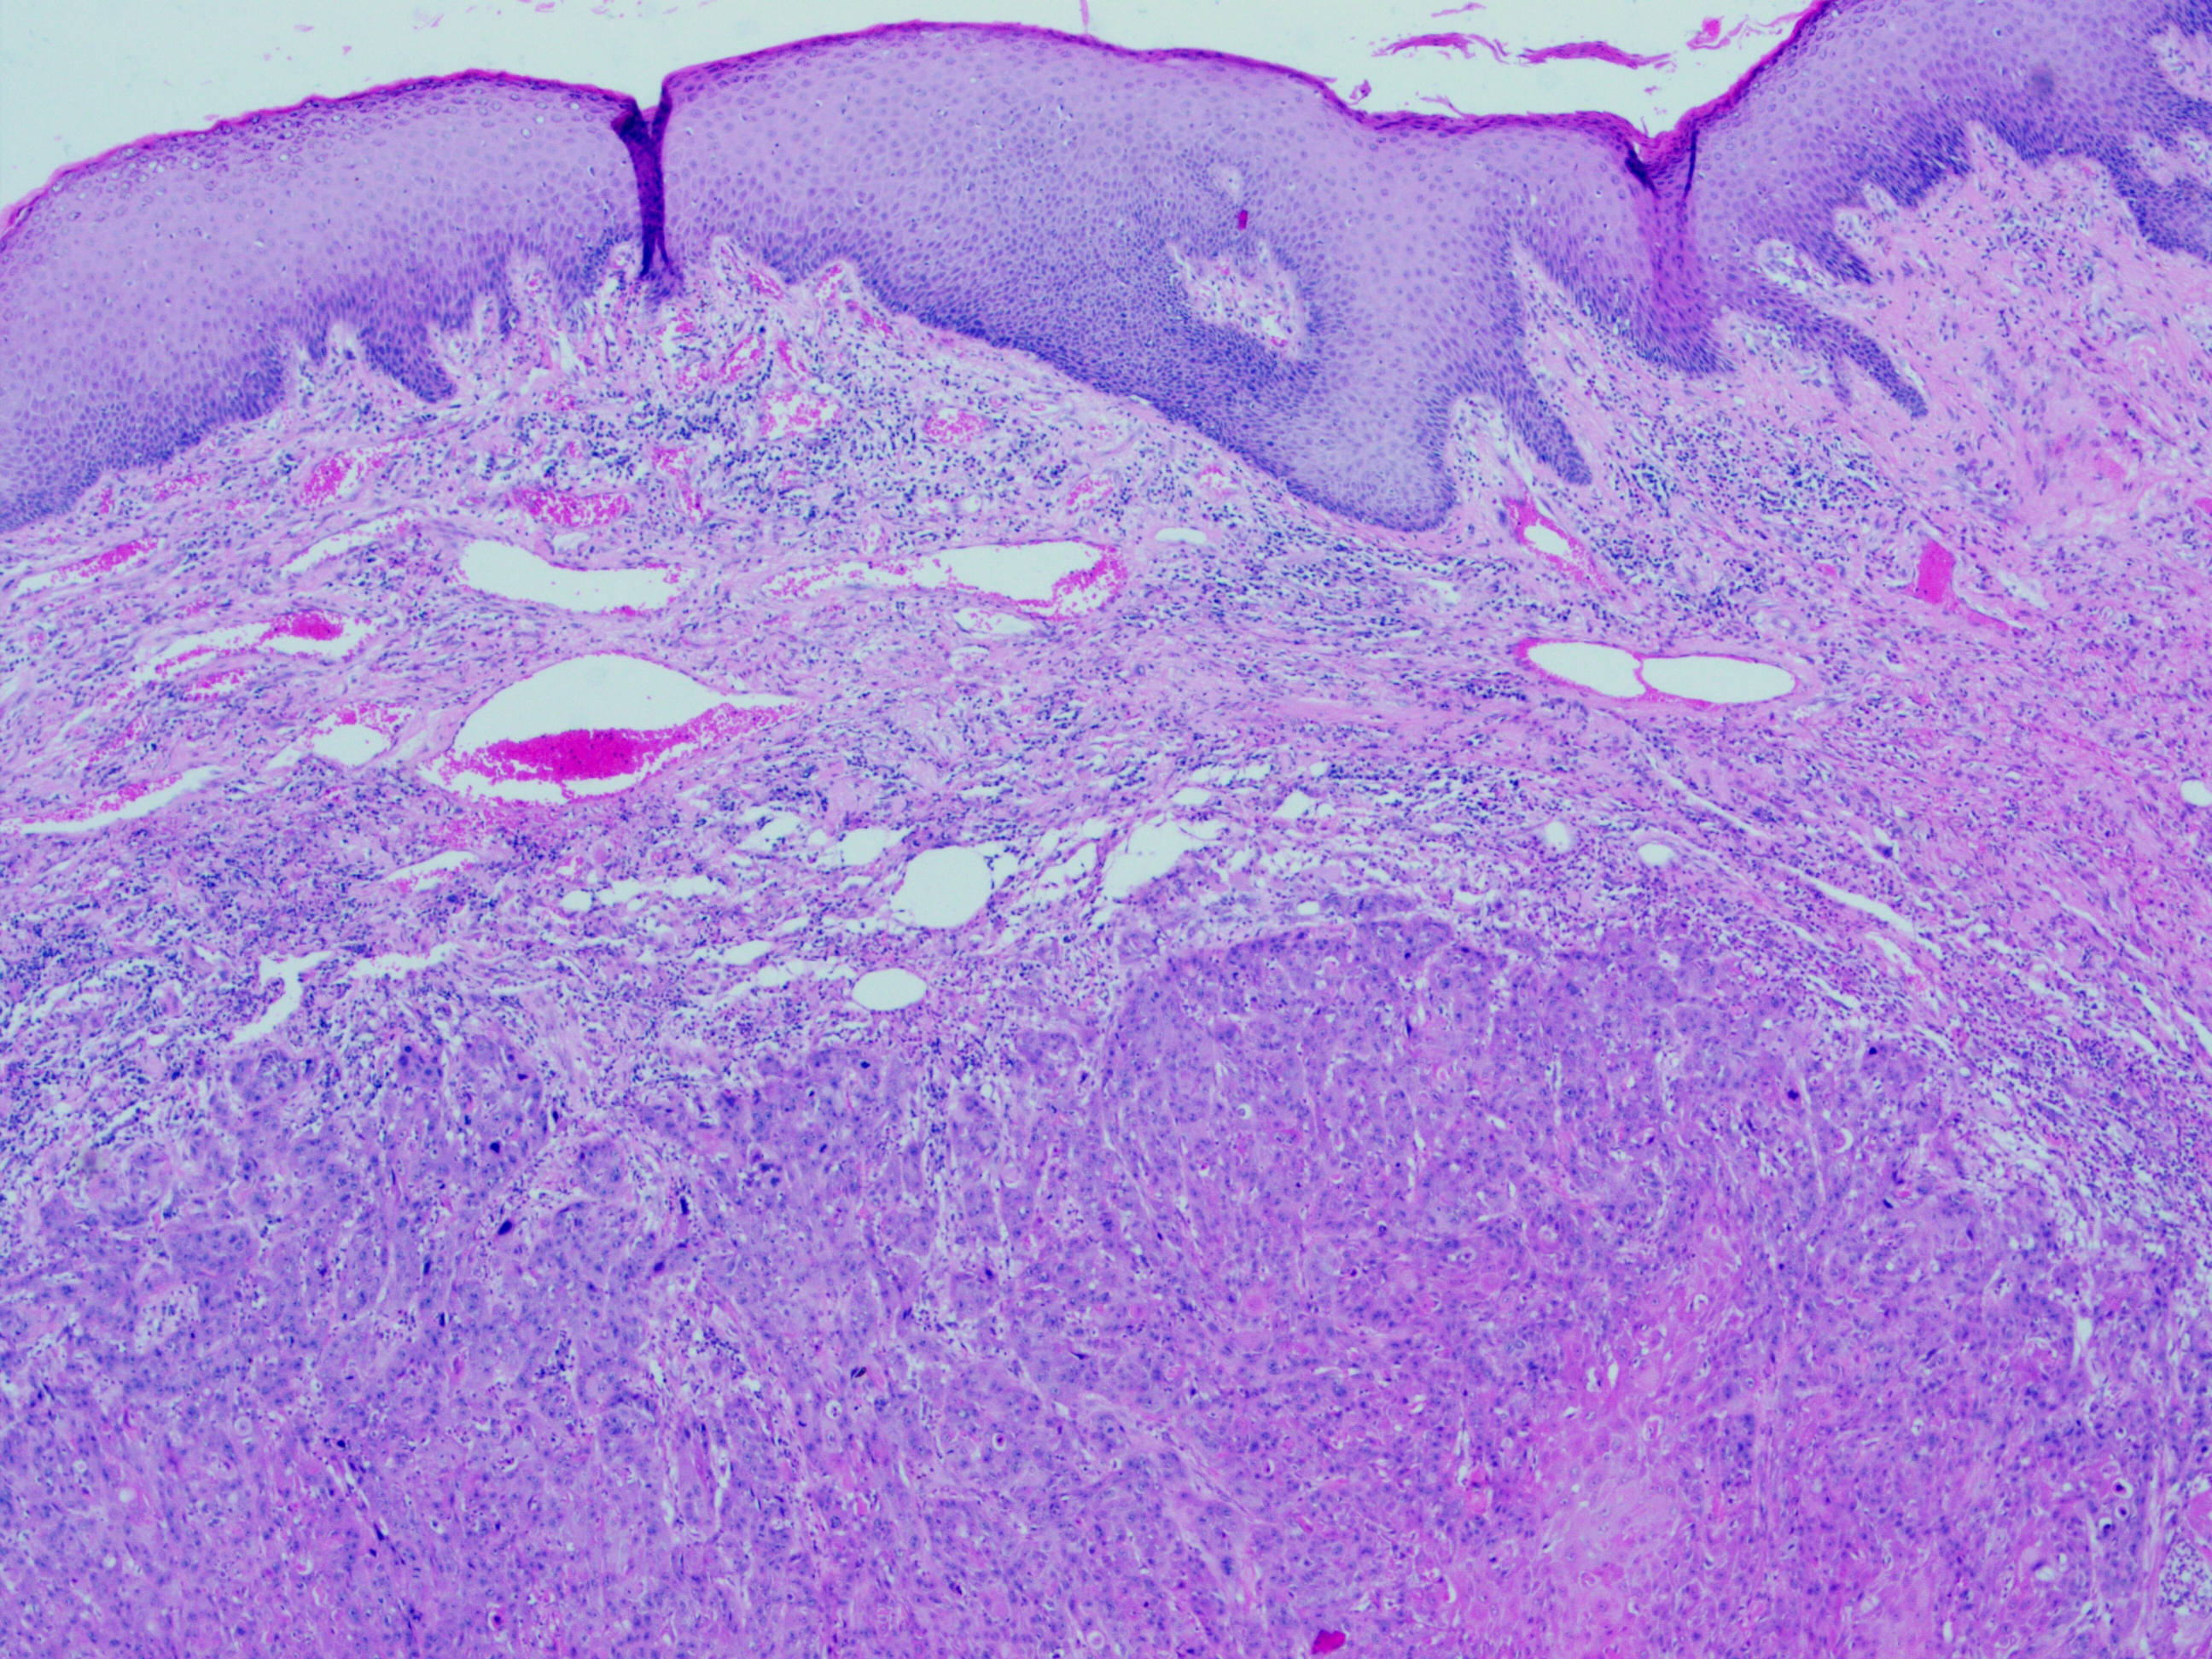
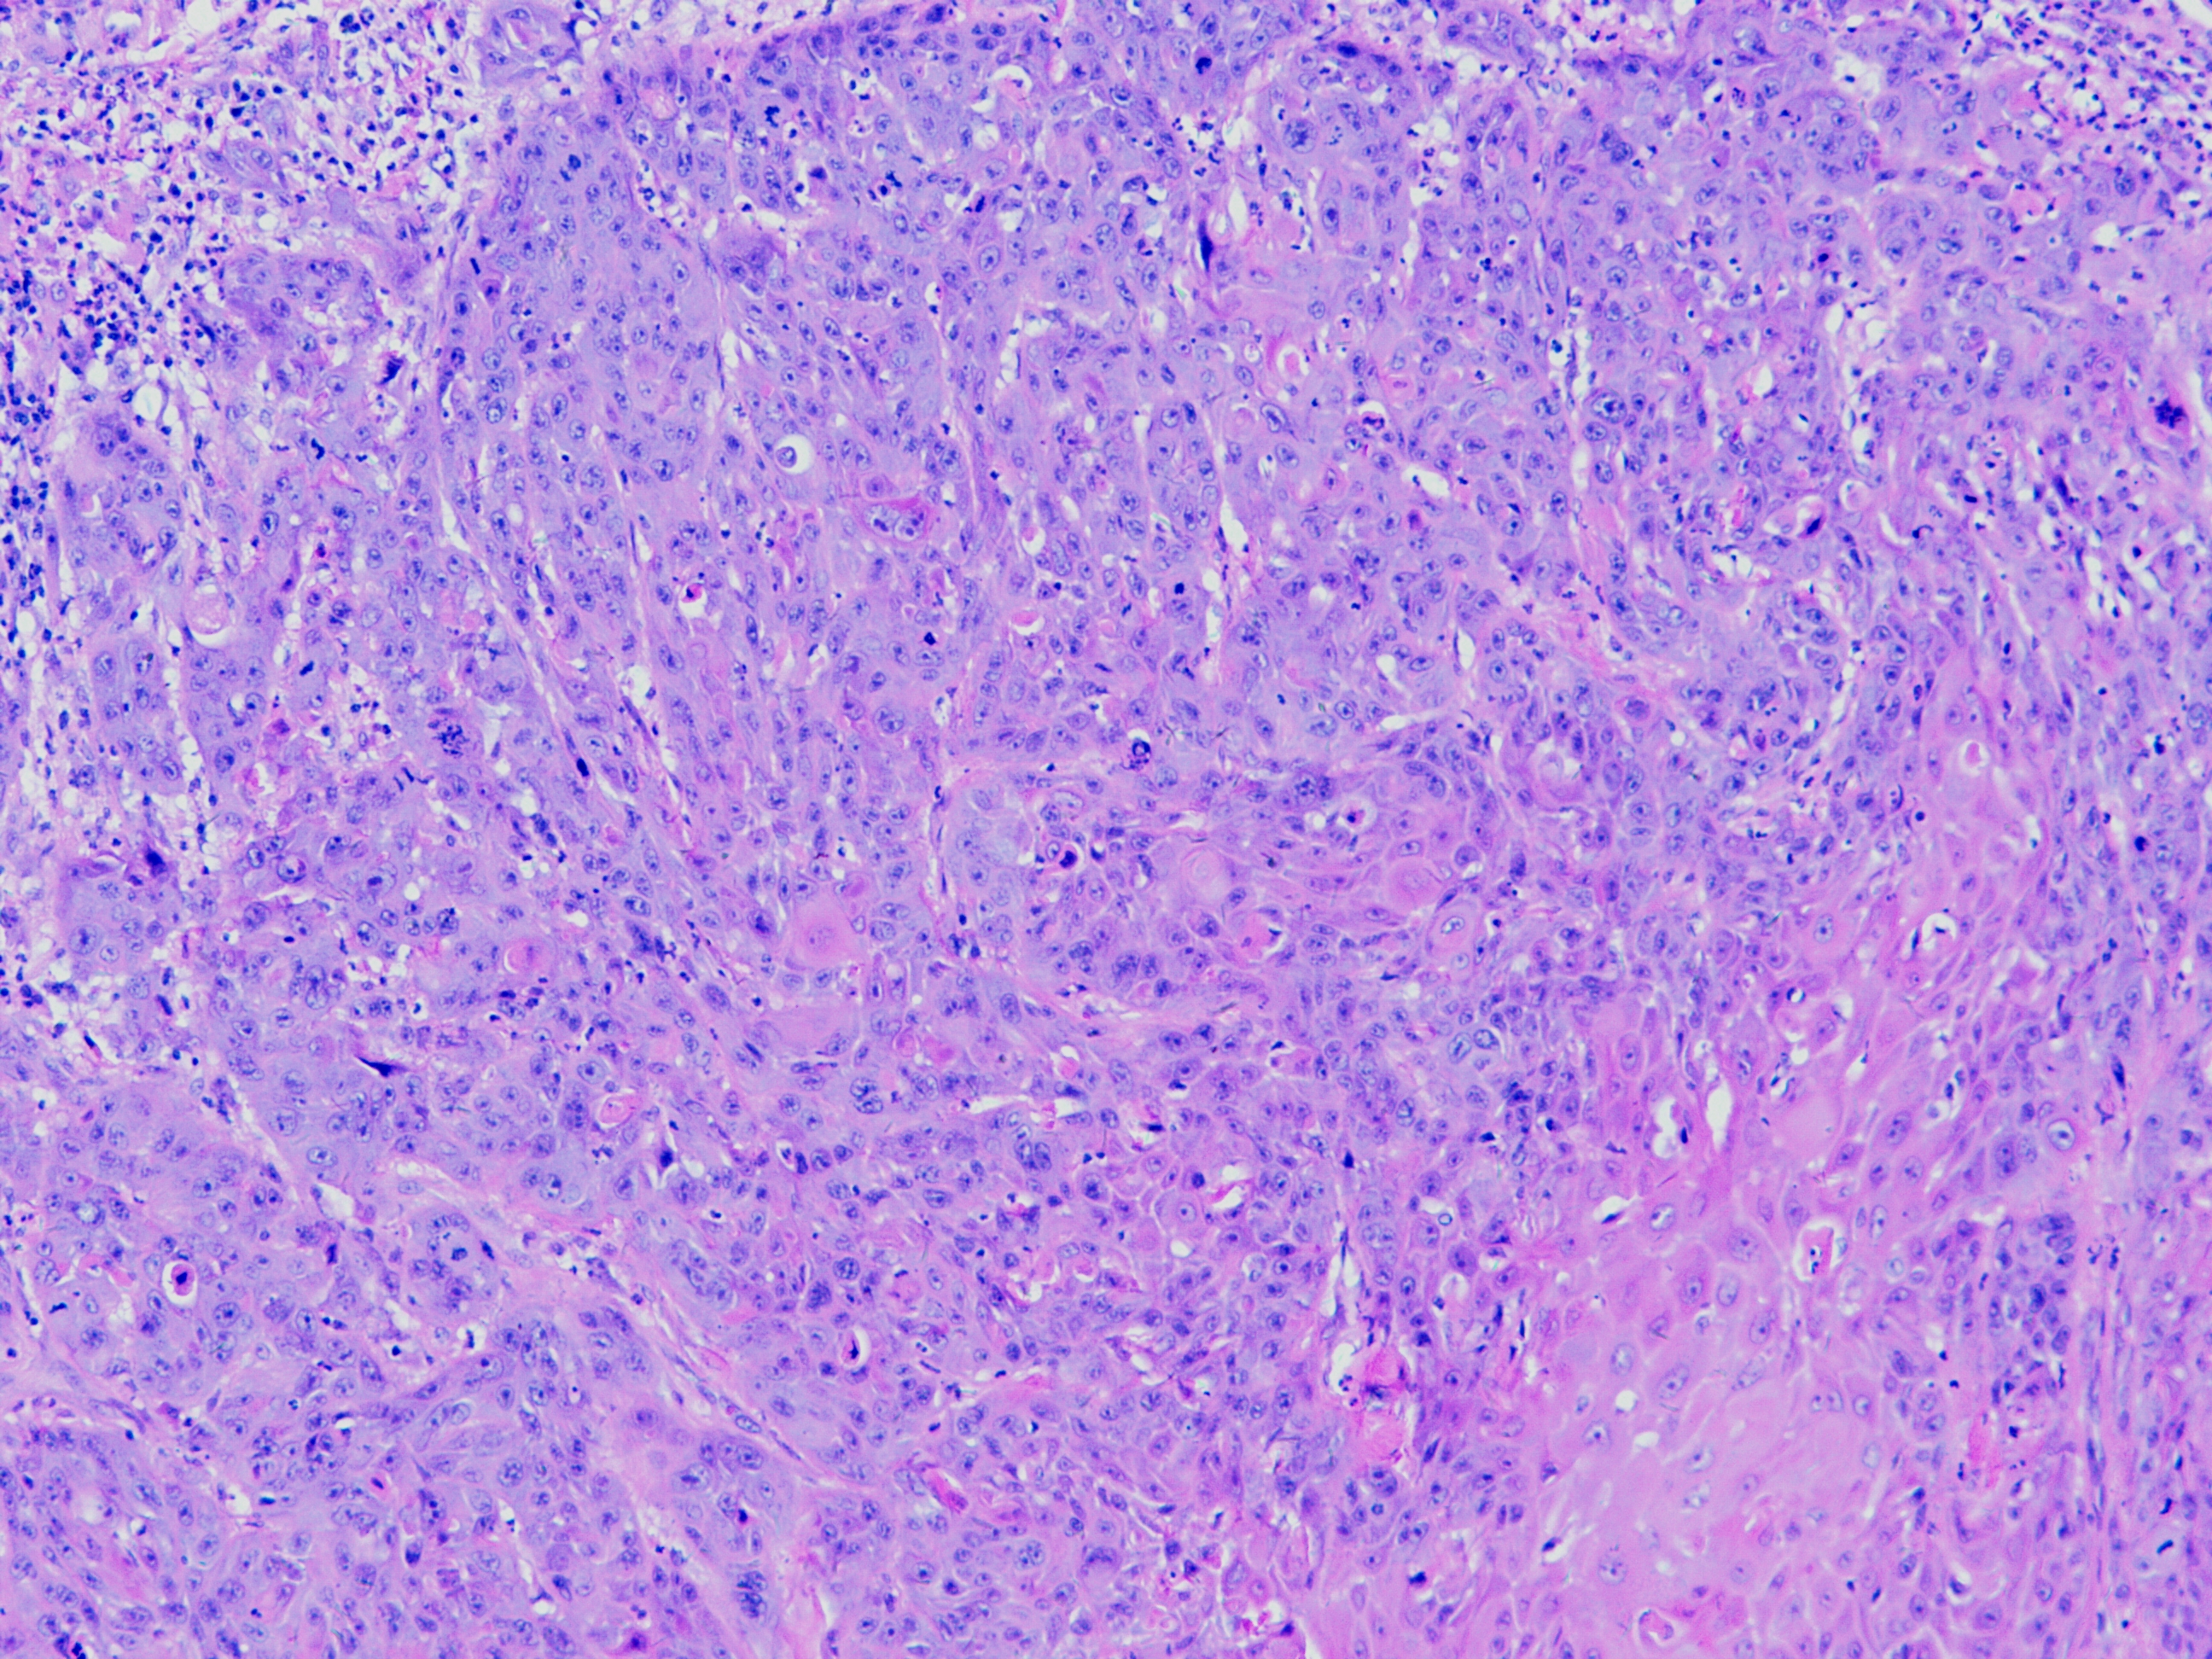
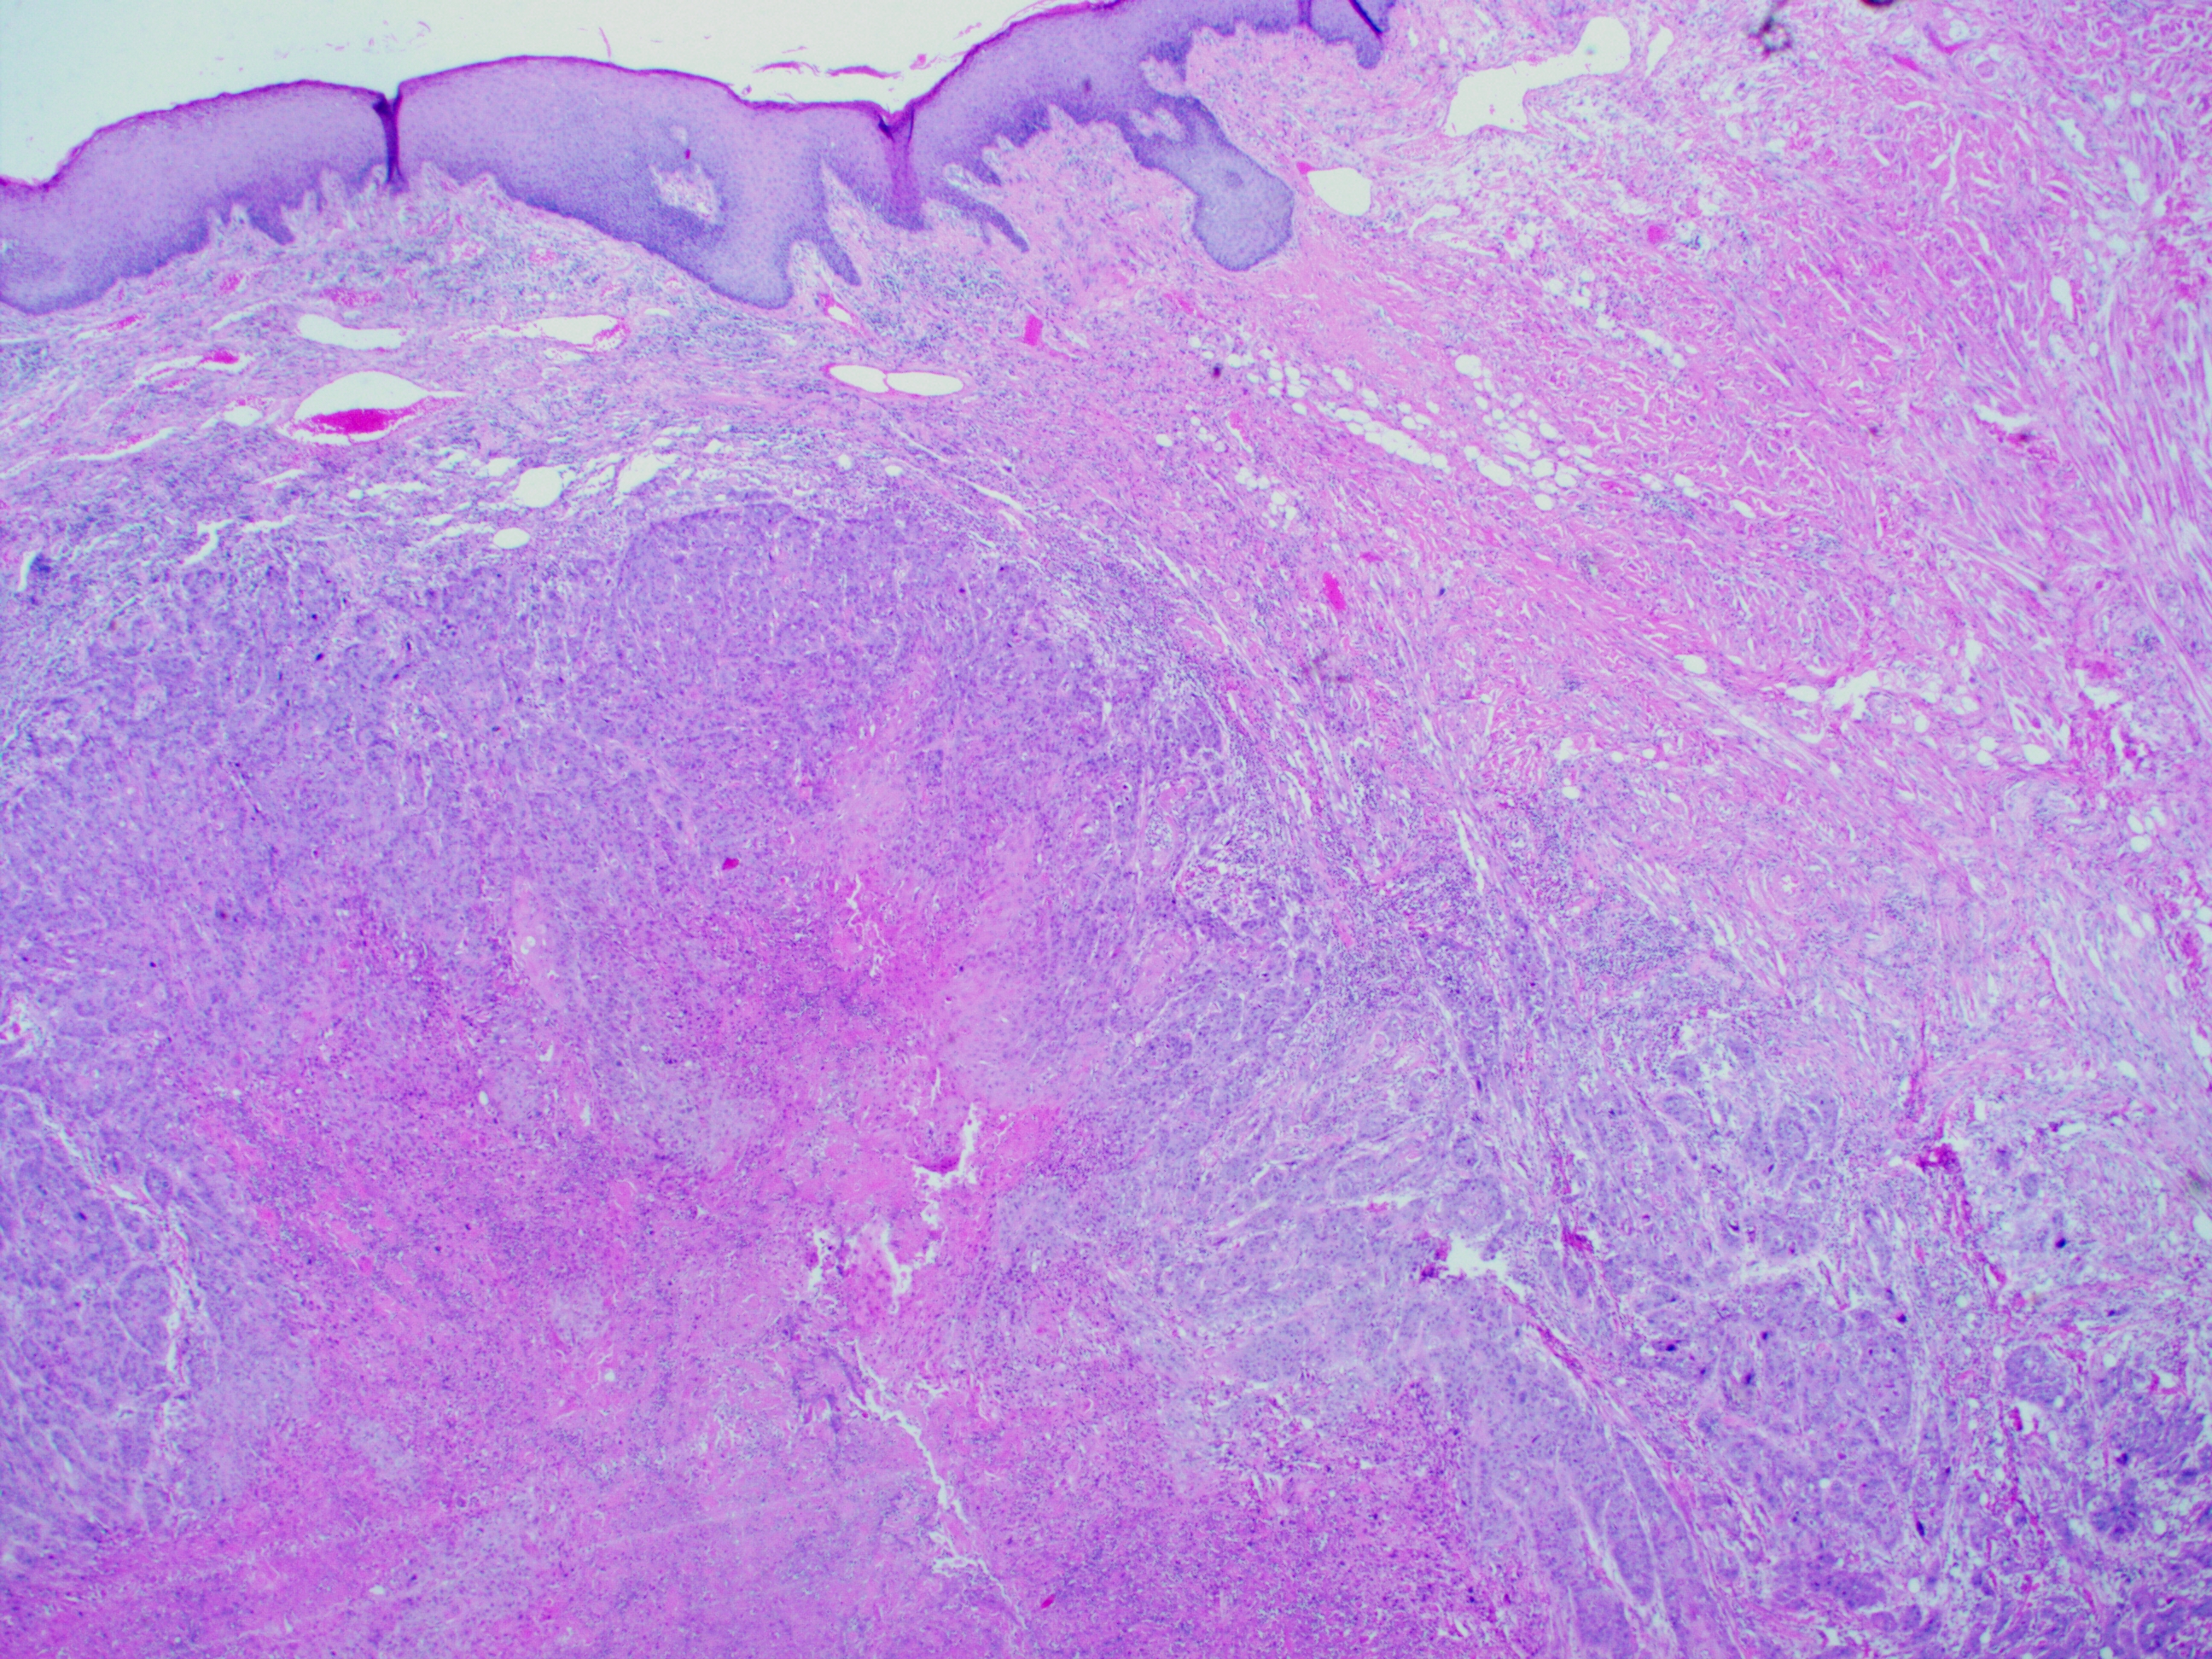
Three microscope photos at ×40, ×100 and ×20, in that order: a lesion removed from the gingiva or jaw, stained with H&E, showing the tumor.
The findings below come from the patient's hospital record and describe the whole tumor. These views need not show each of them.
Diagnosis: squamous cell carcinoma
Histologic grade: moderately differentiated
Perineural invasion: recorded
Vascular invasion: not recorded
Lymph node metastasis: not recorded
Resection margin: clear of tumor